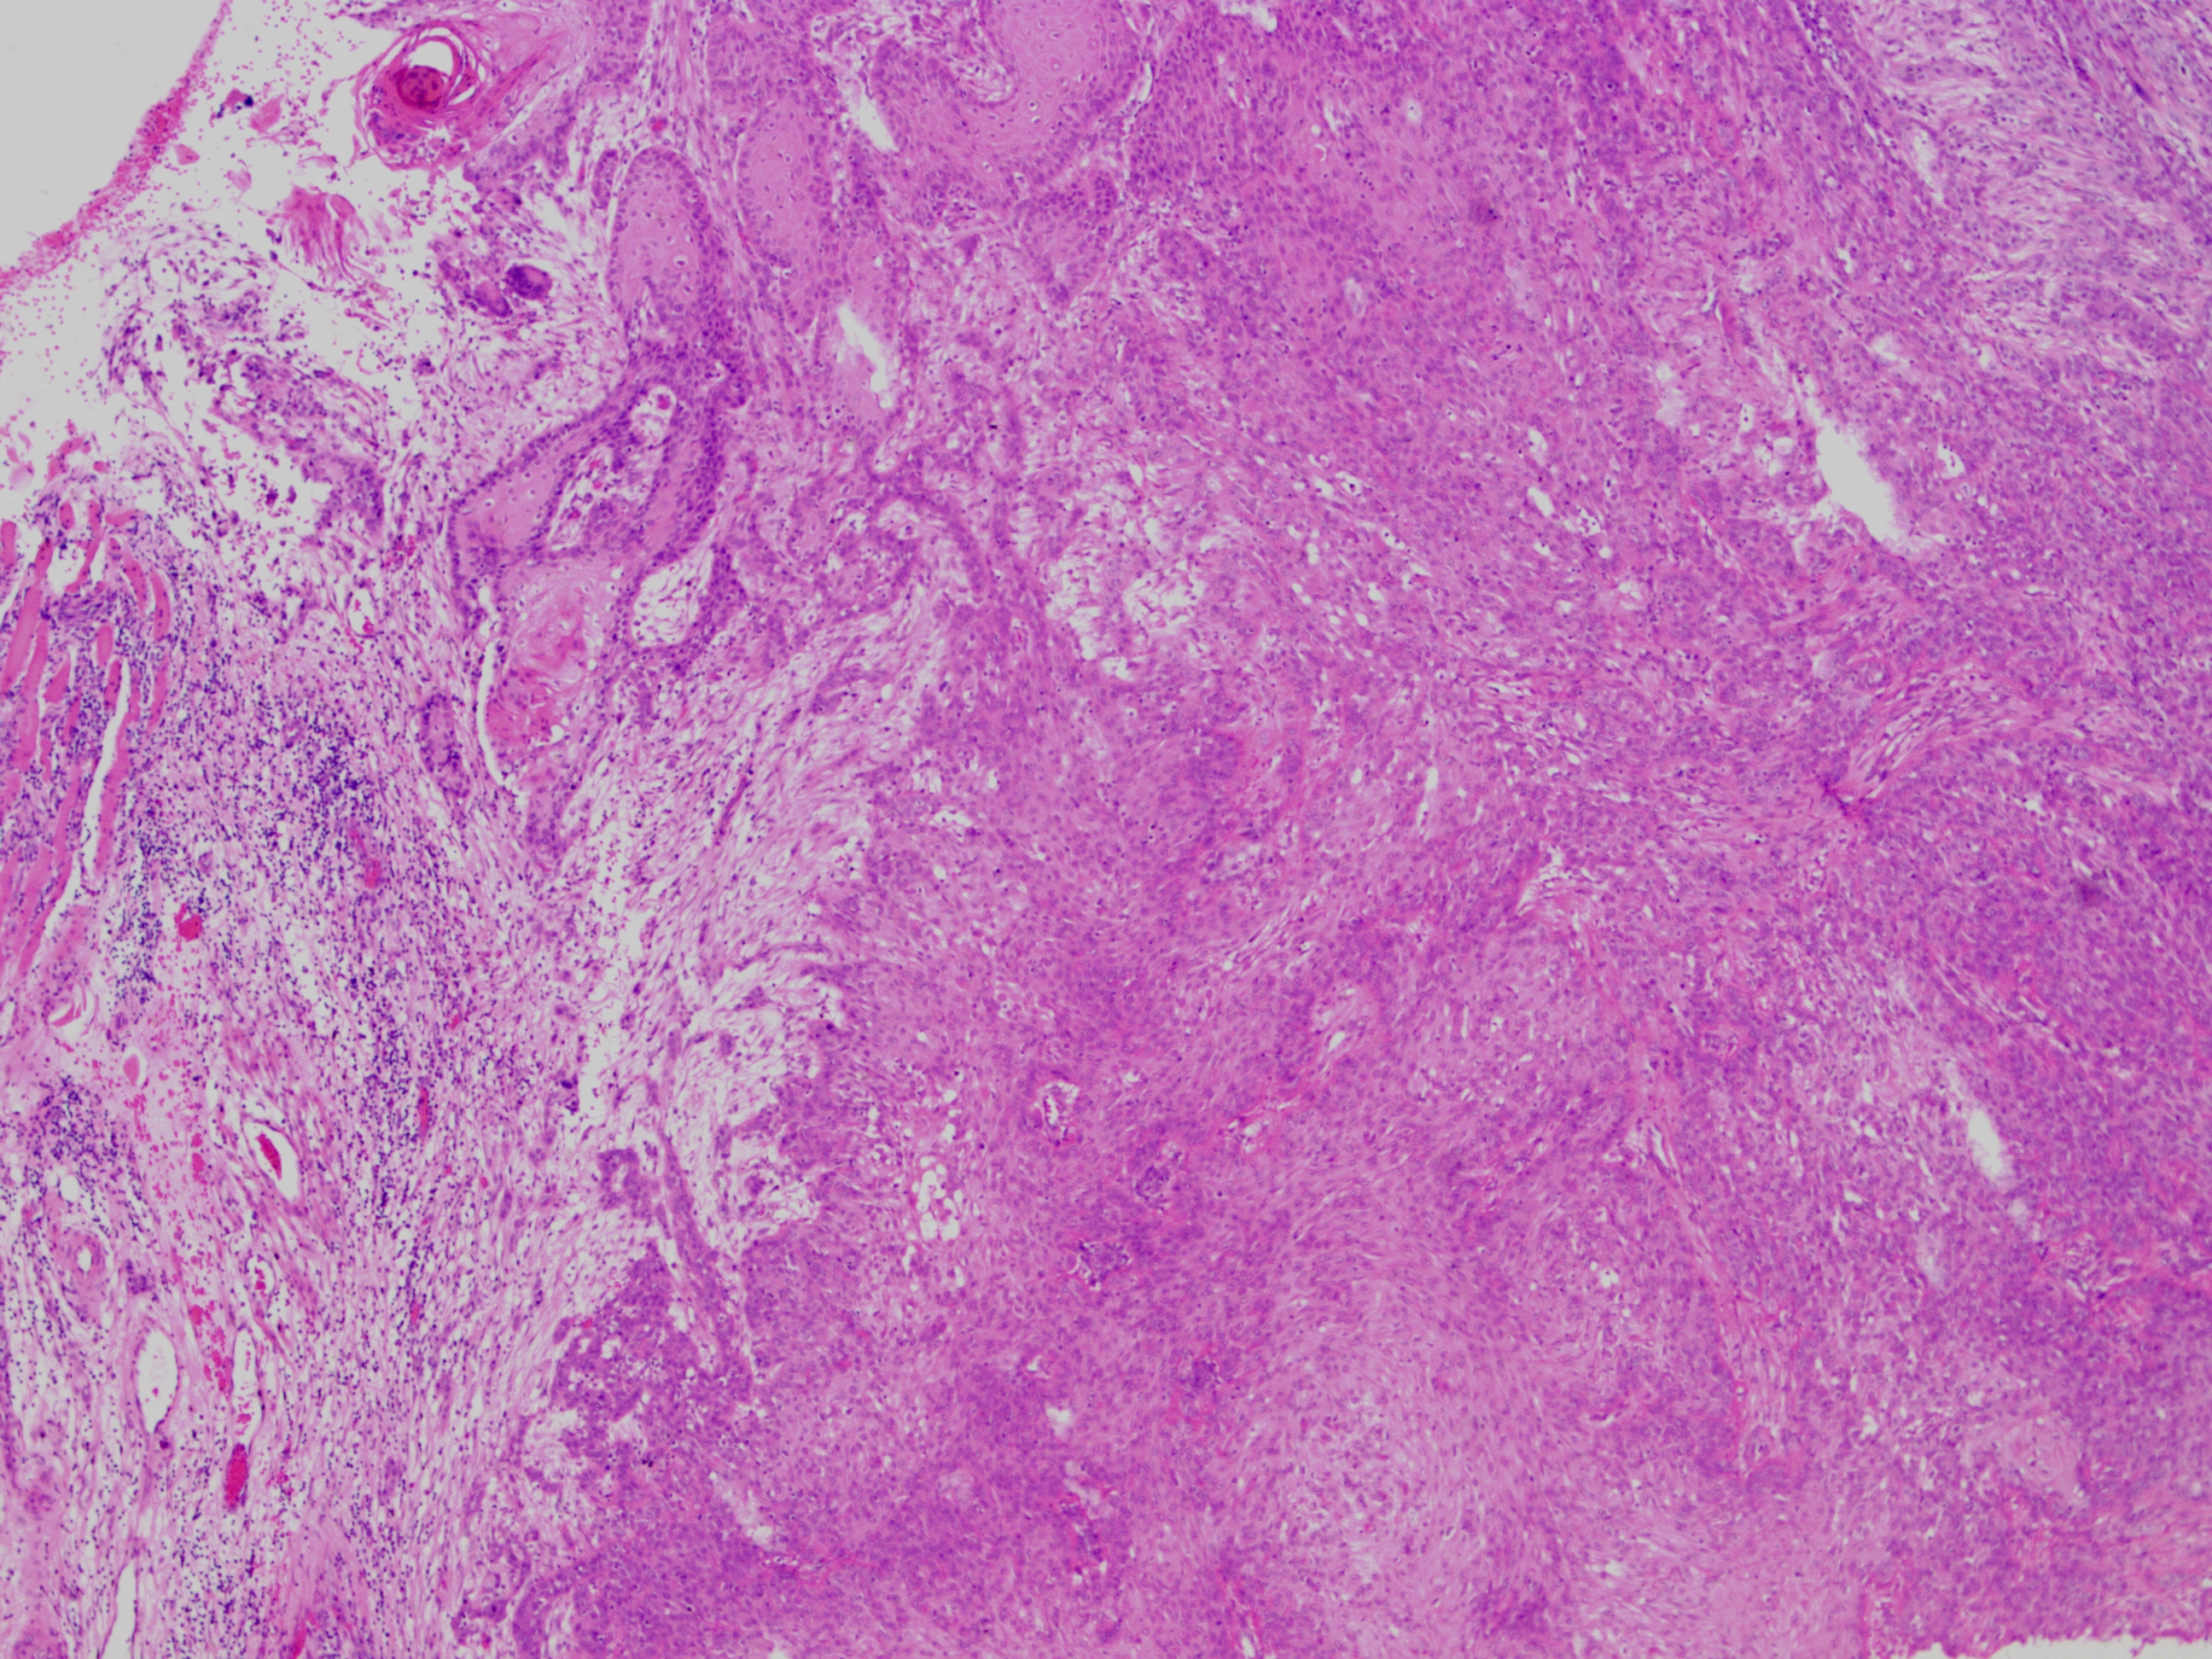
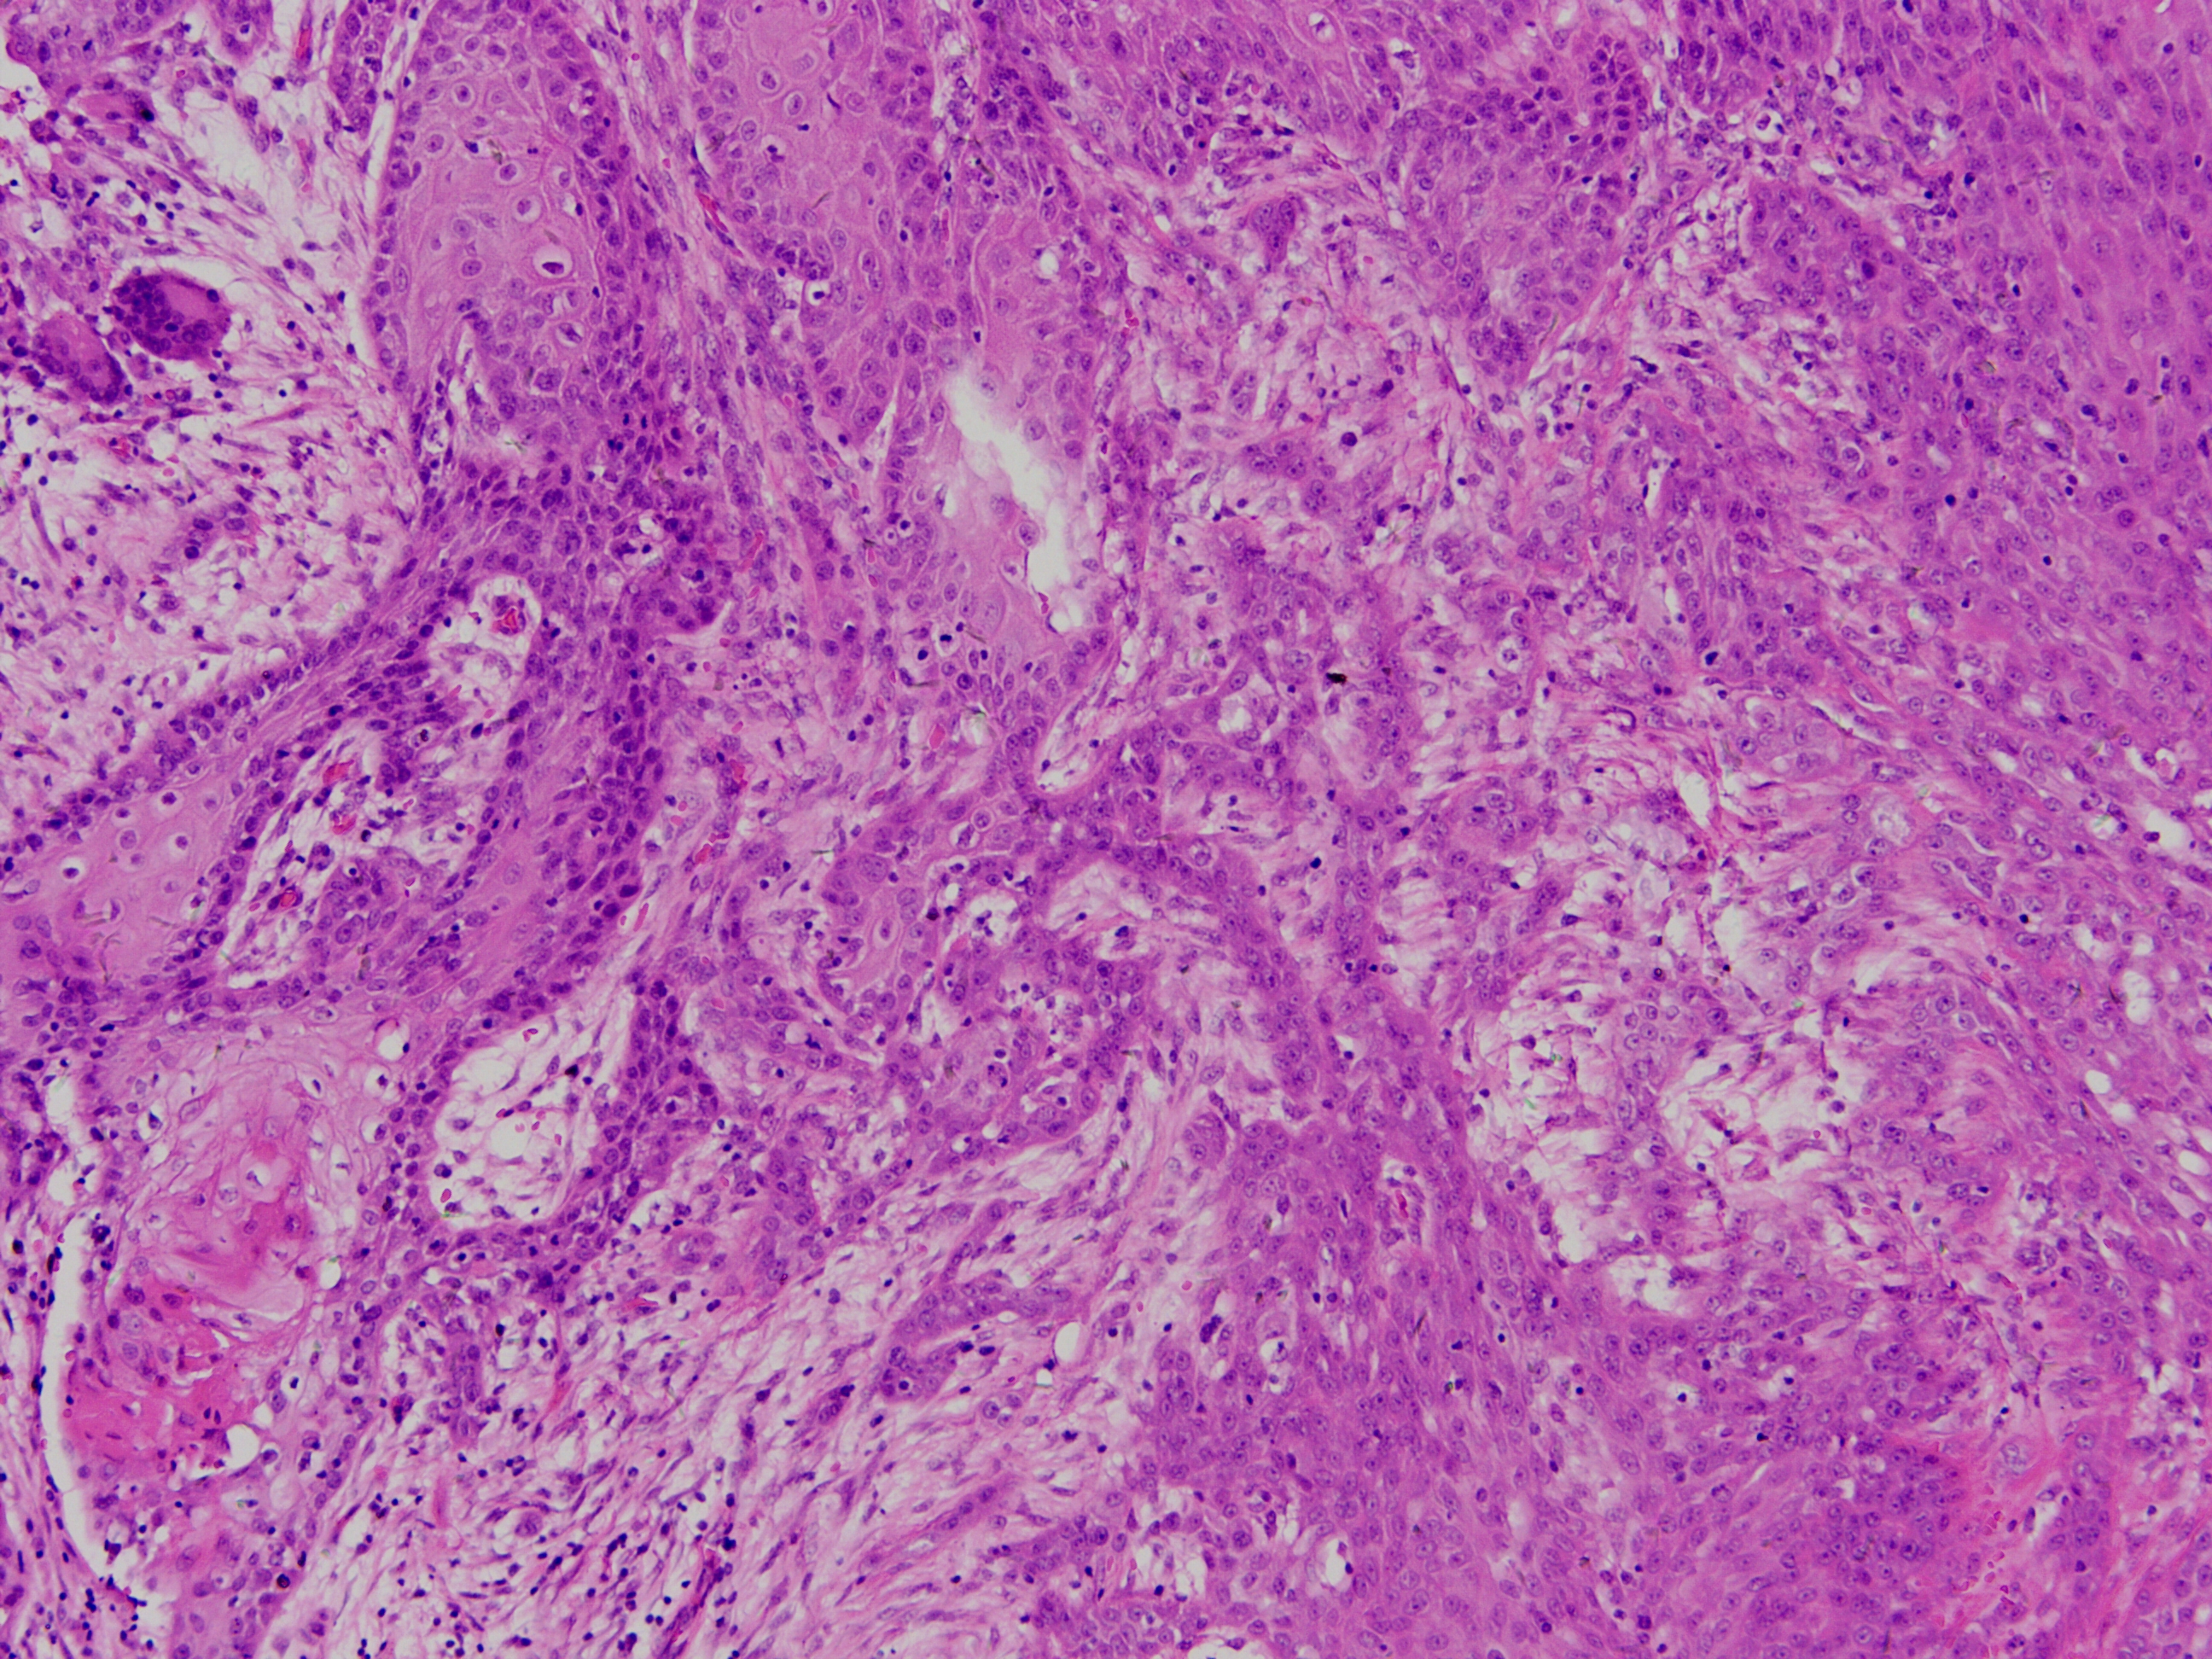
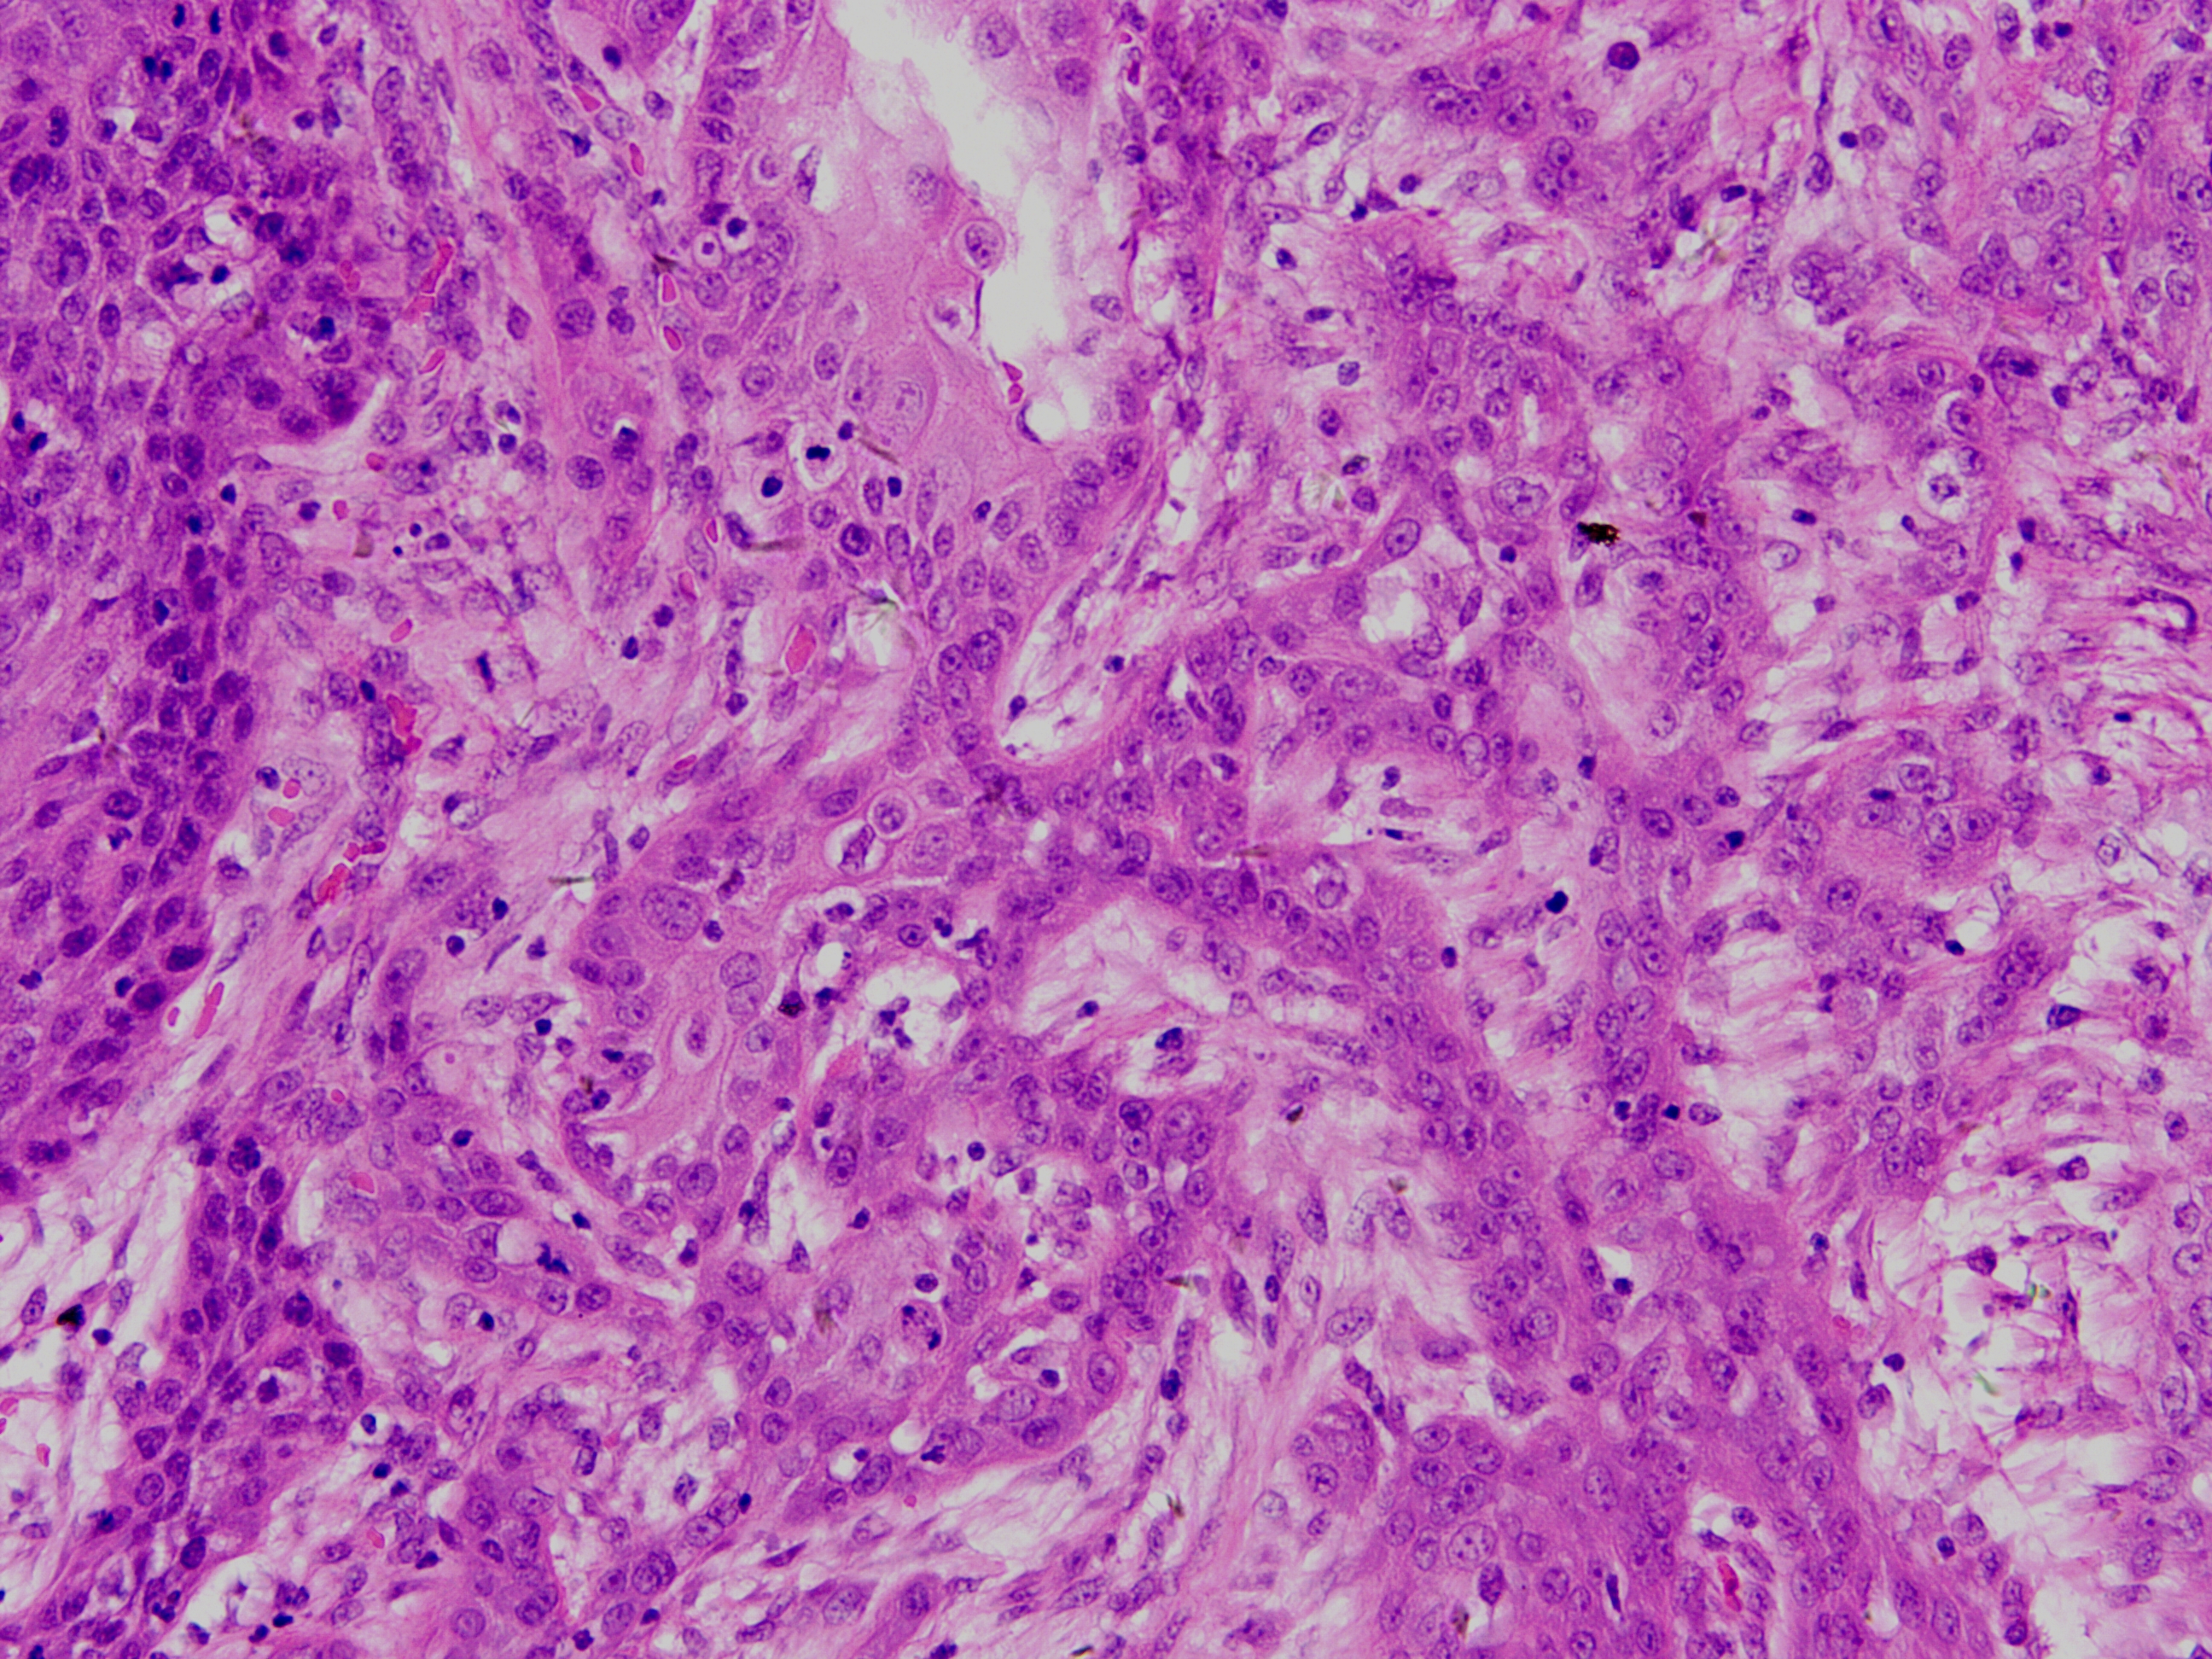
Histology of a lesion of the tongue (H&E). The pathologist photographed the tumor core at original magnifications of x40, x100 and x200, in that order.
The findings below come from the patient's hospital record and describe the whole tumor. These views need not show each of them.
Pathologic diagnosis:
Moderately differentiated squamous cell carcinoma of the tongue.
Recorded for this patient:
Recorded findings include lymph node metastasis. There is no record of vascular invasion or perineural invasion. The record gives the surgical margin as clear of tumor.